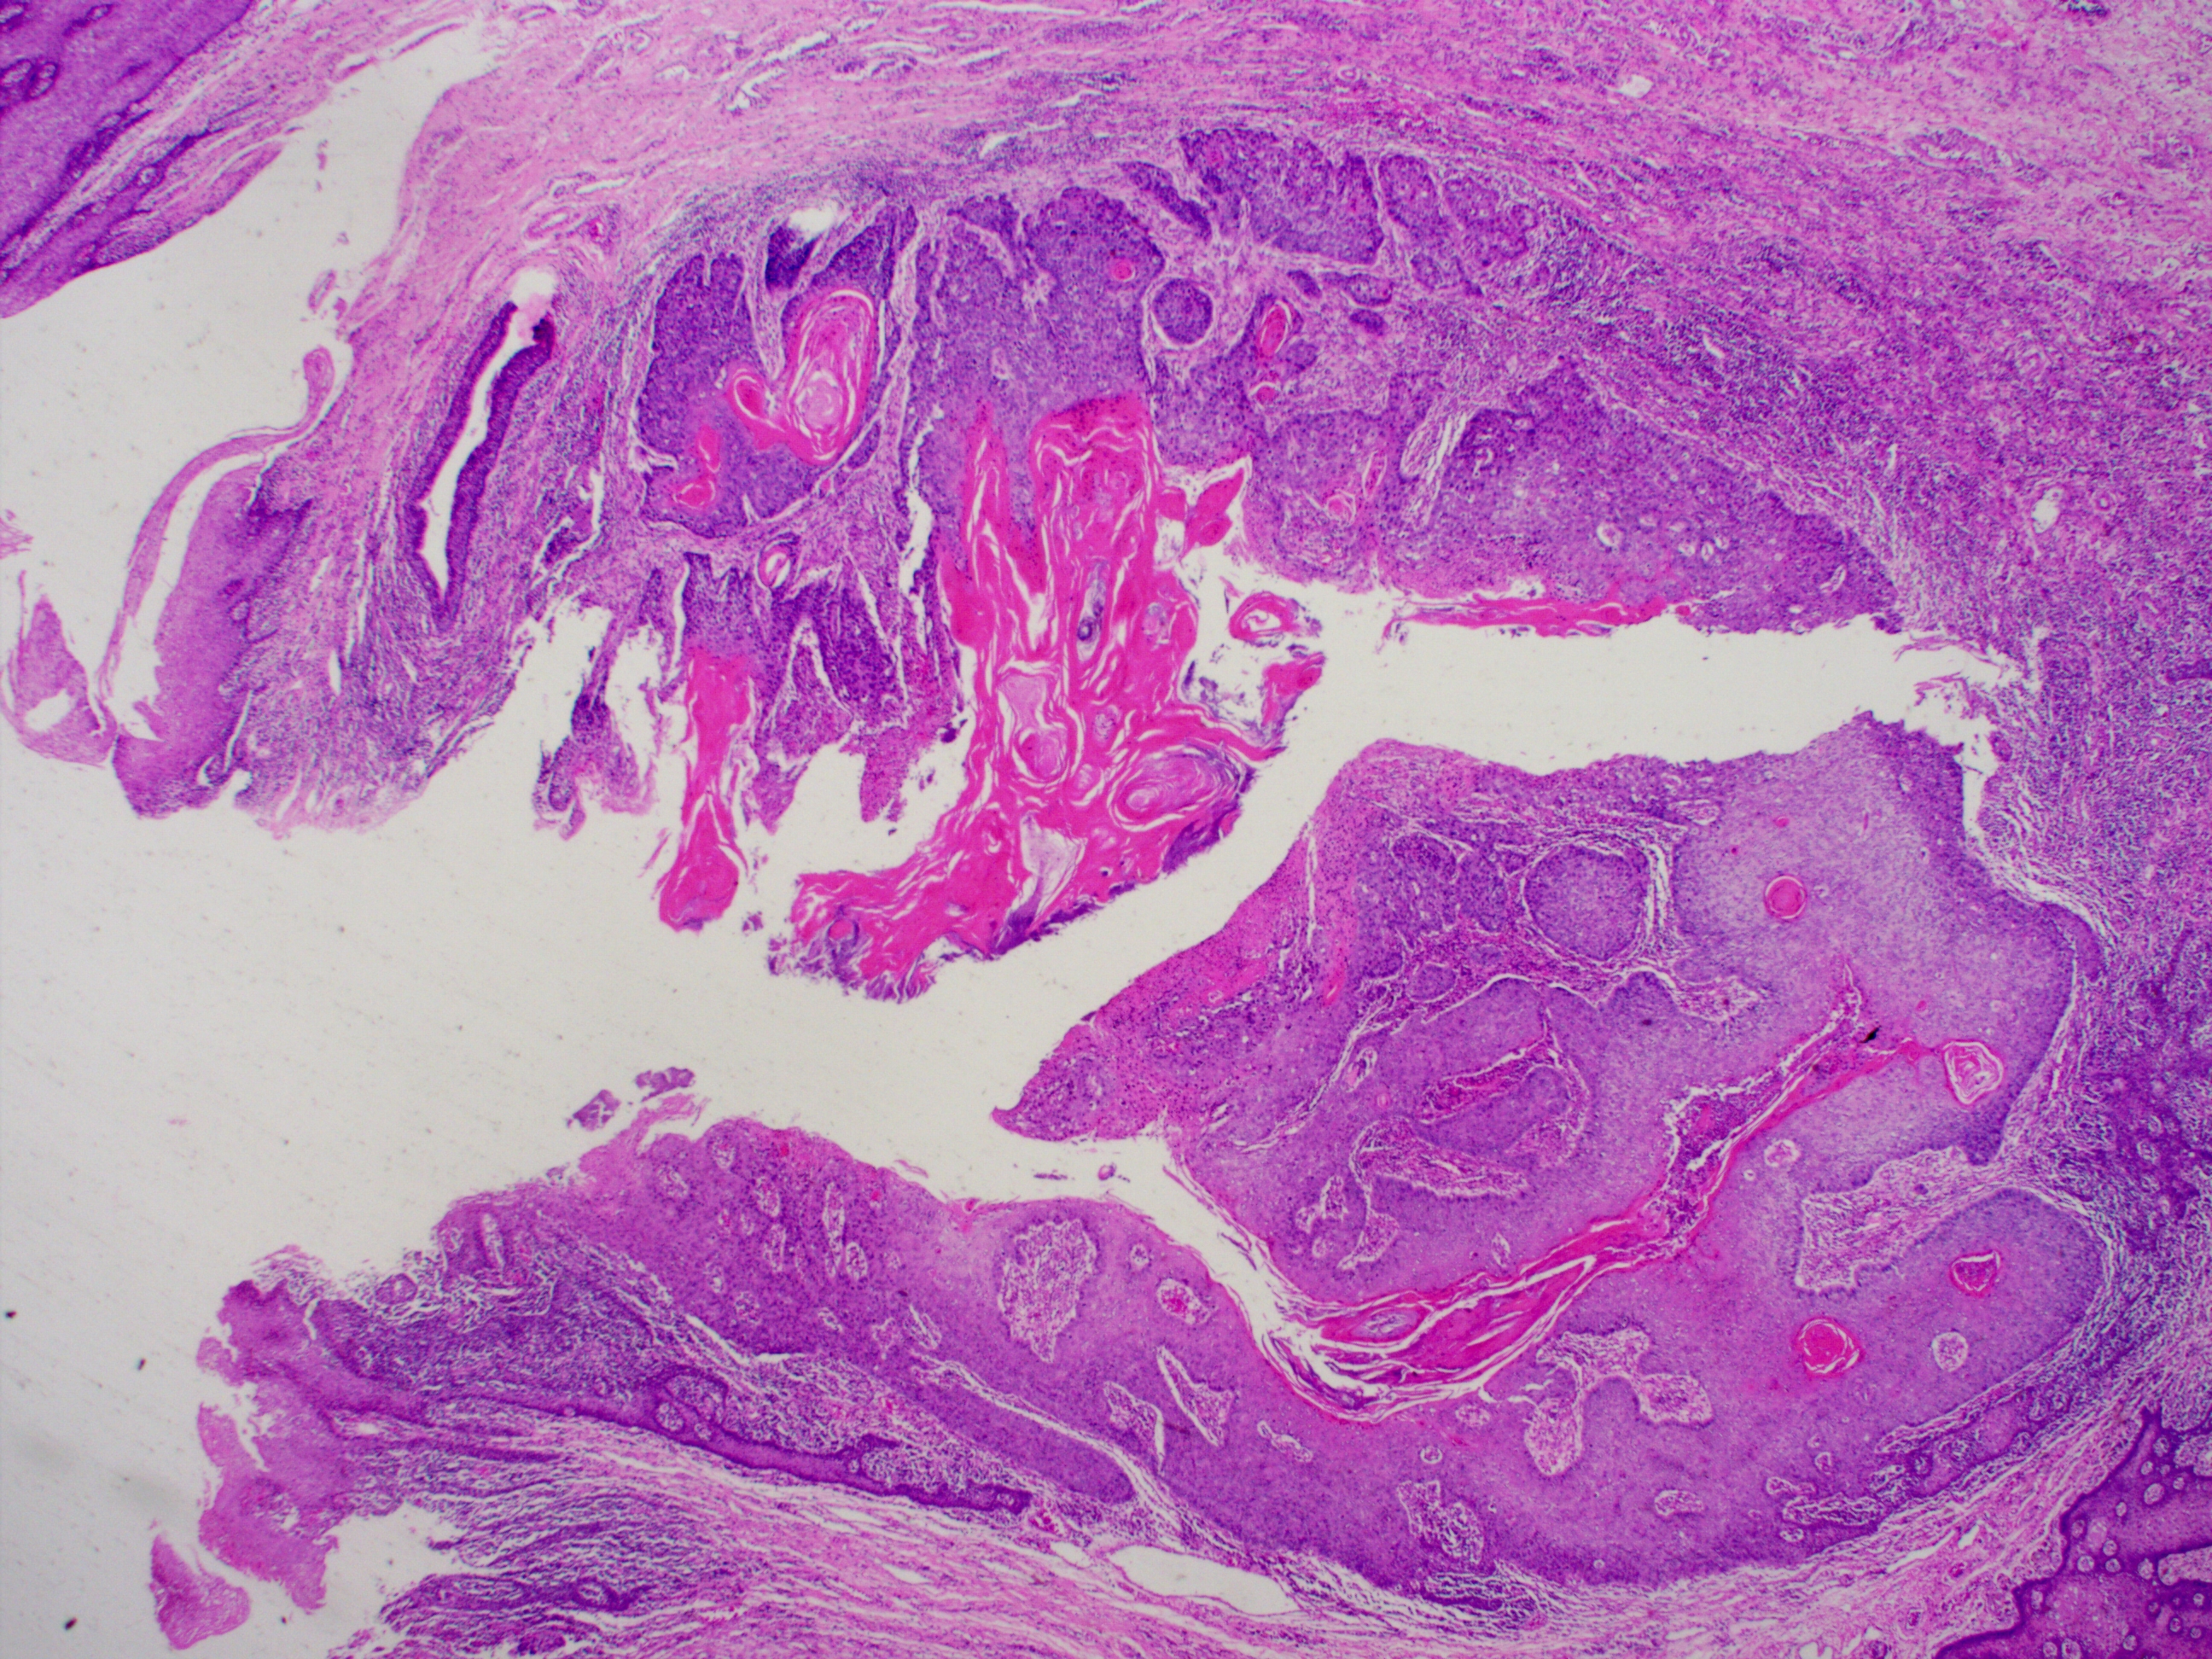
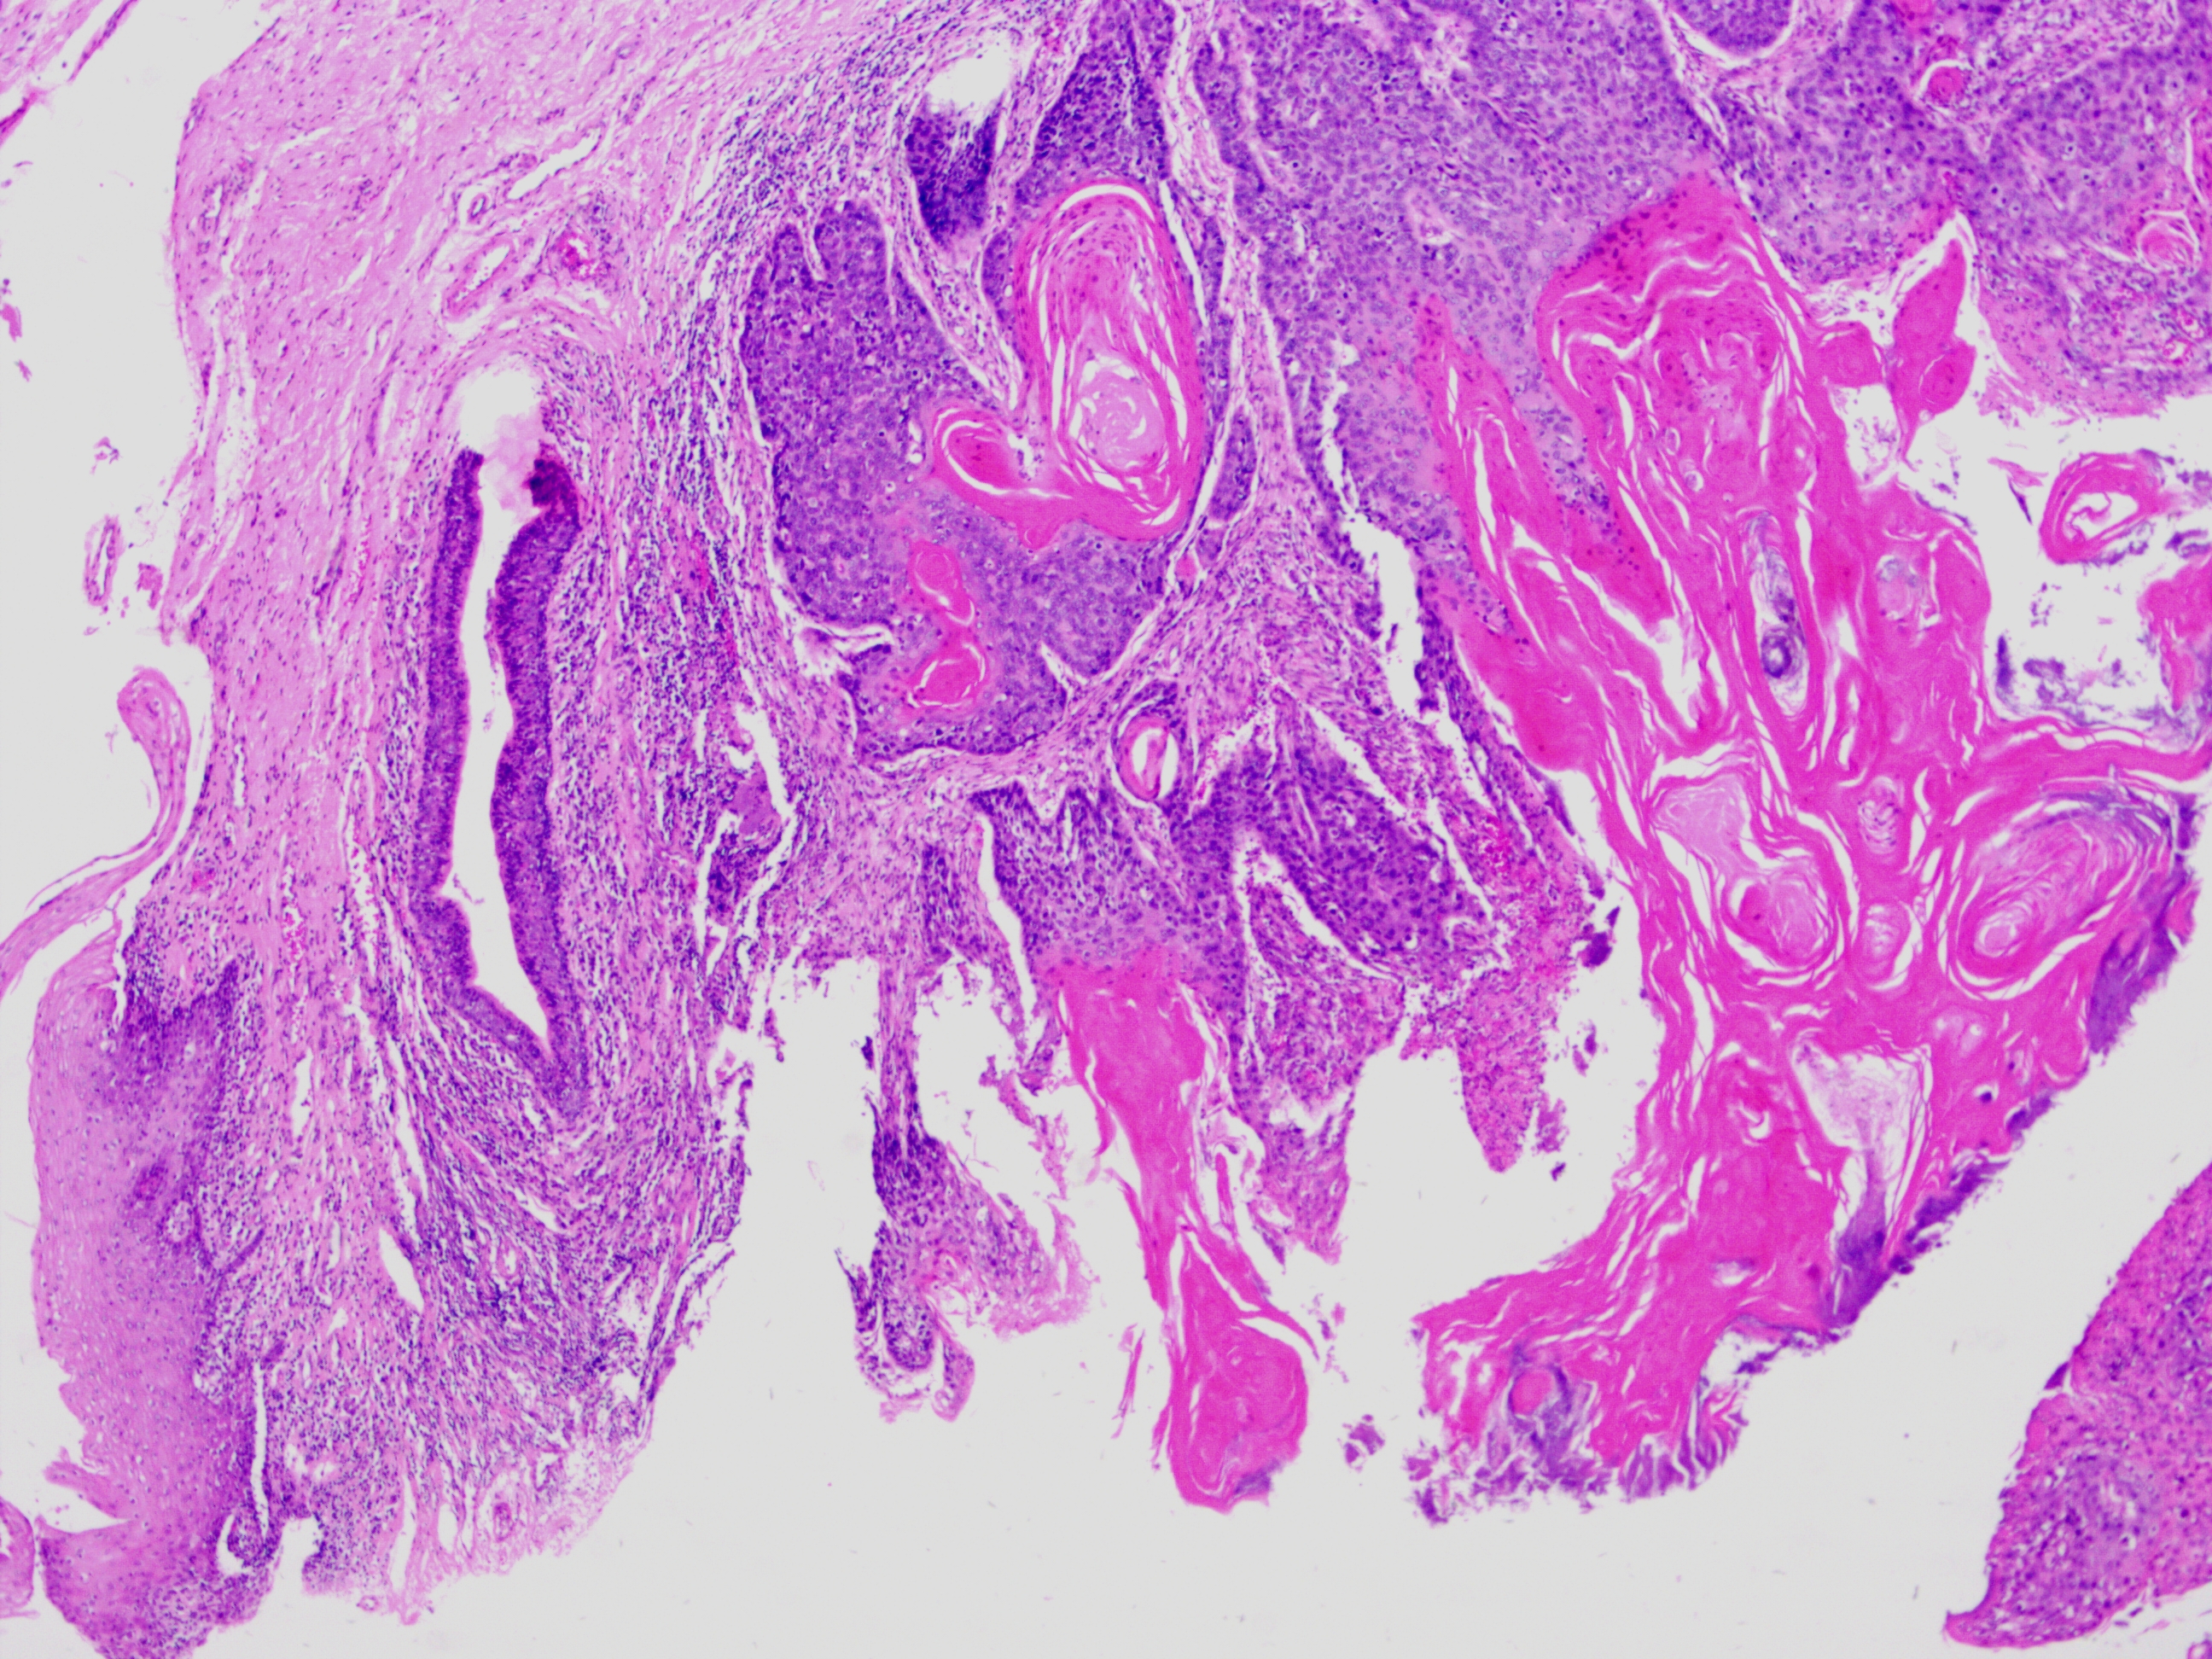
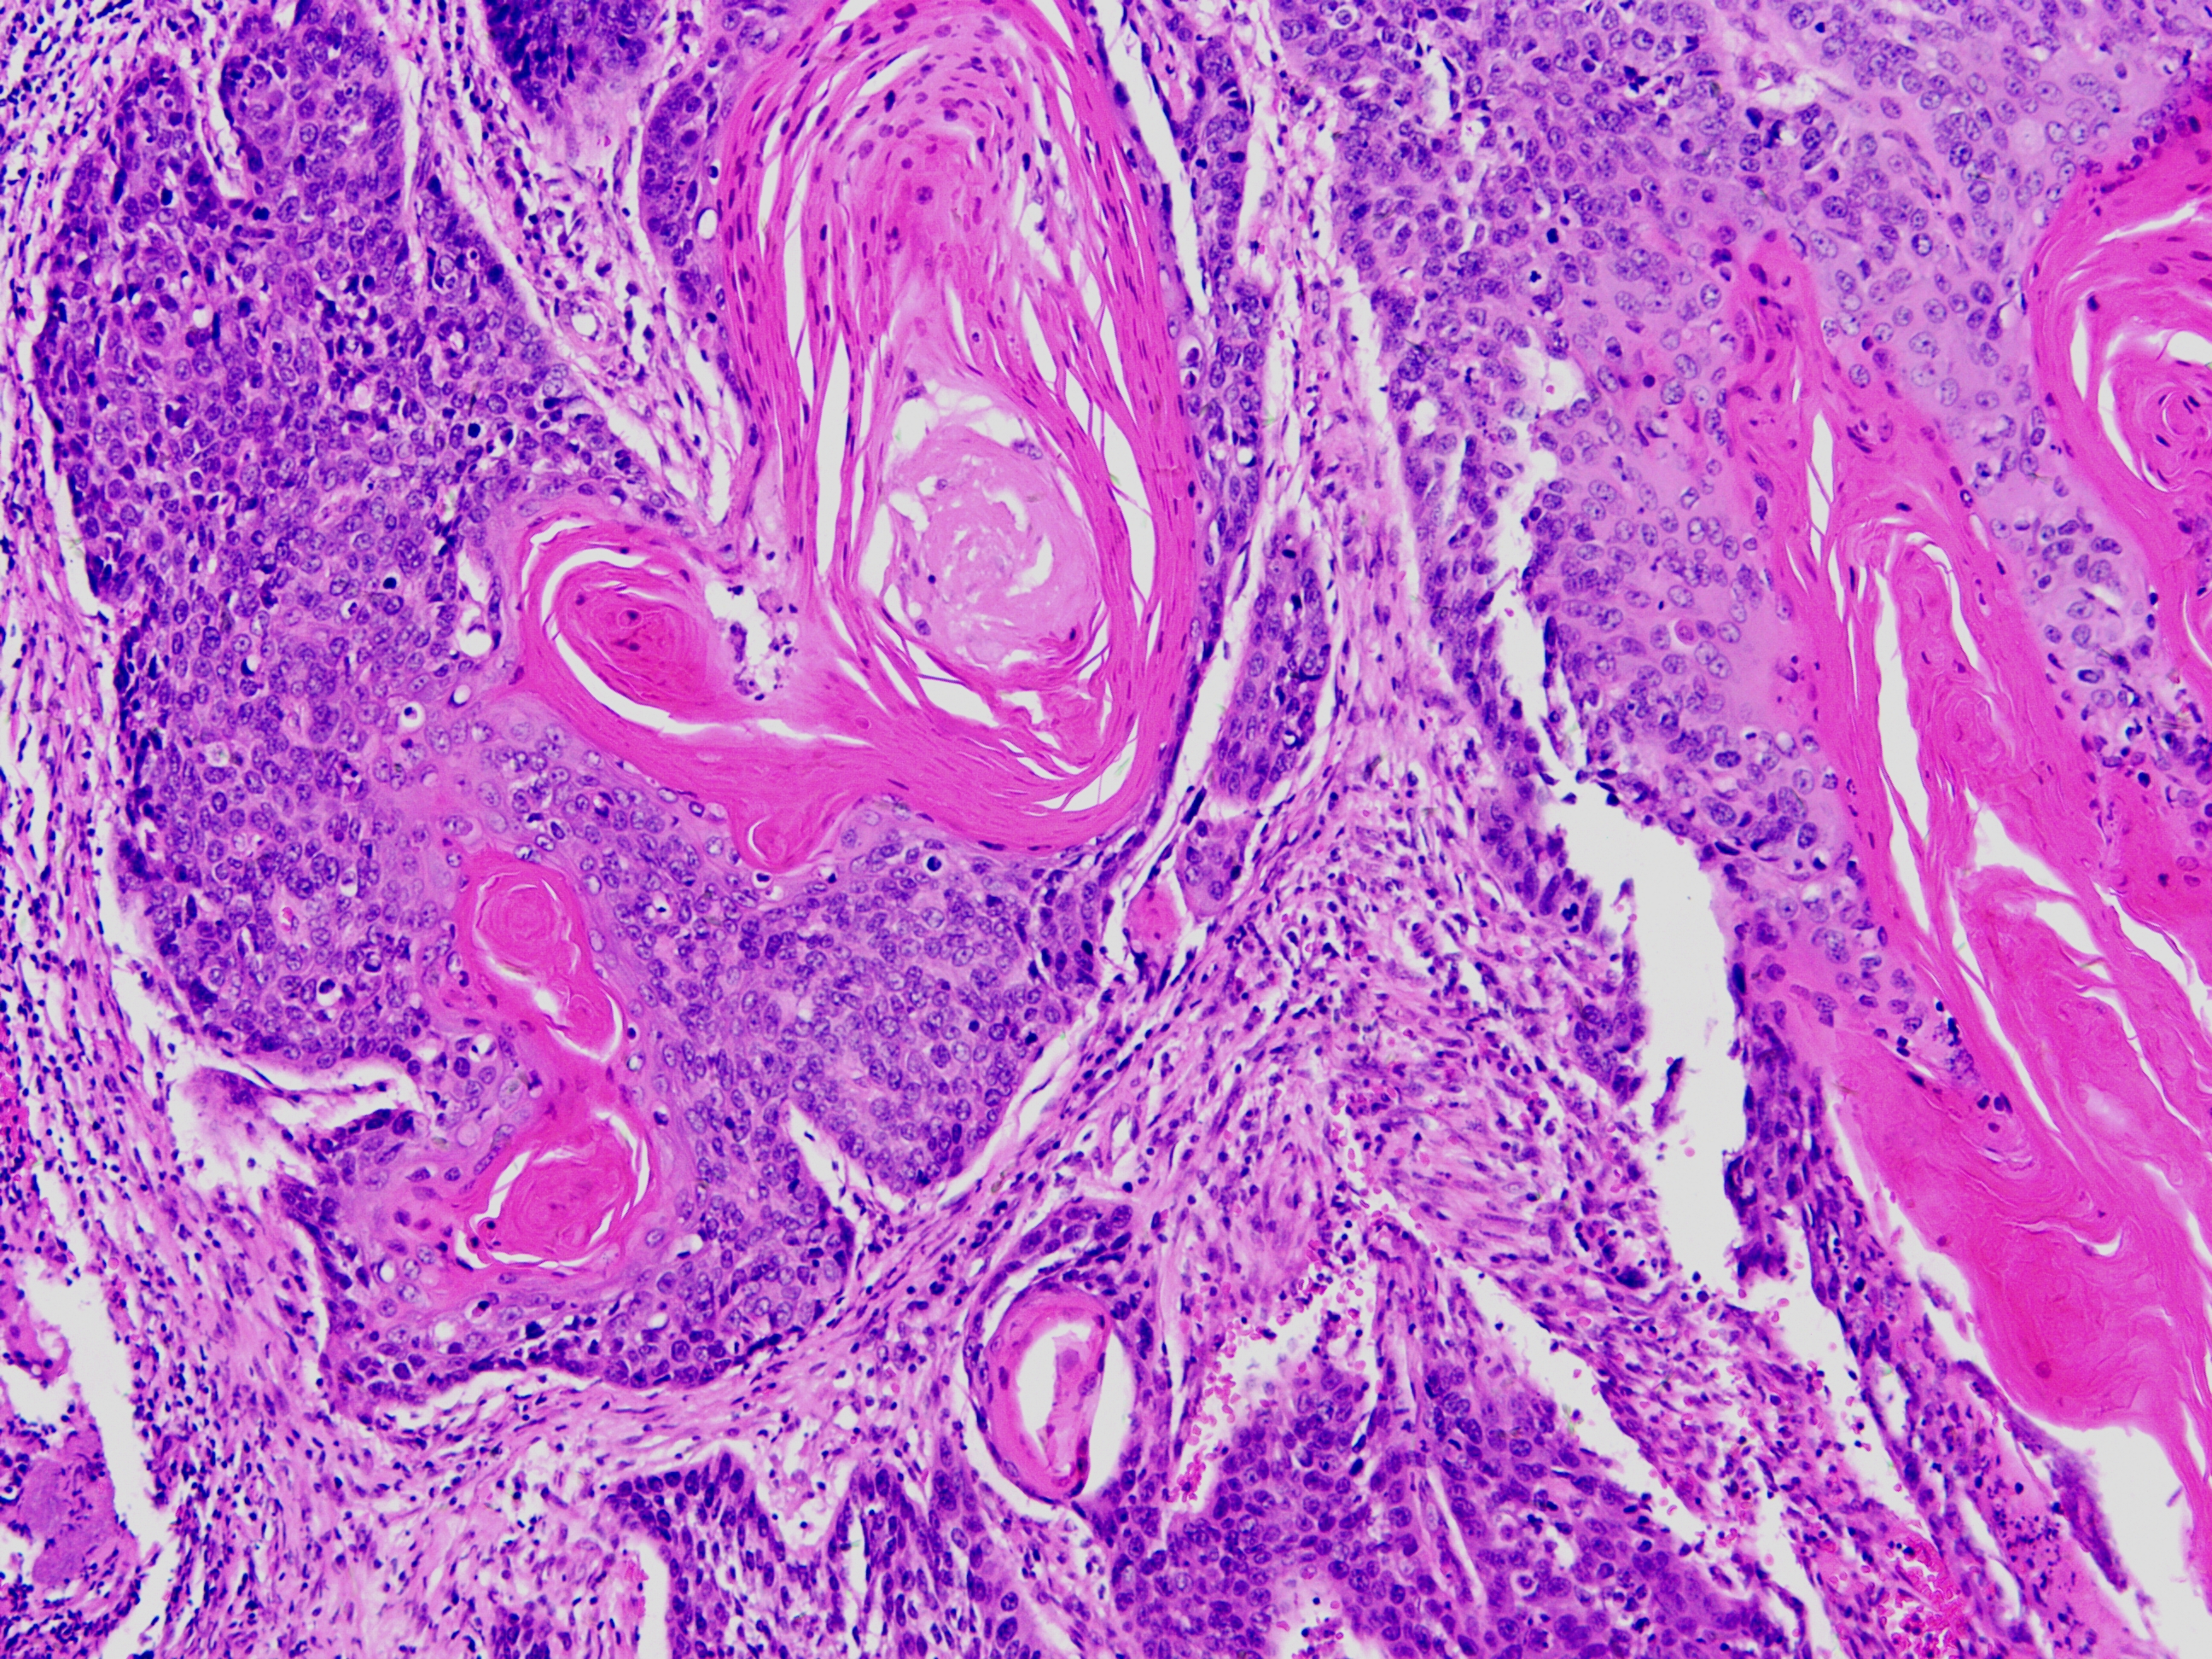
H&E-stained tissue from a patient who had surgery for a lesion of the floor of the mouth. The photos show the lesion with objectives of 2×, 4× and 10×, in that order.
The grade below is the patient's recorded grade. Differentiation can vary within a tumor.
Diagnosis: oral squamous cell carcinoma
Tumor differentiation: moderately differentiated